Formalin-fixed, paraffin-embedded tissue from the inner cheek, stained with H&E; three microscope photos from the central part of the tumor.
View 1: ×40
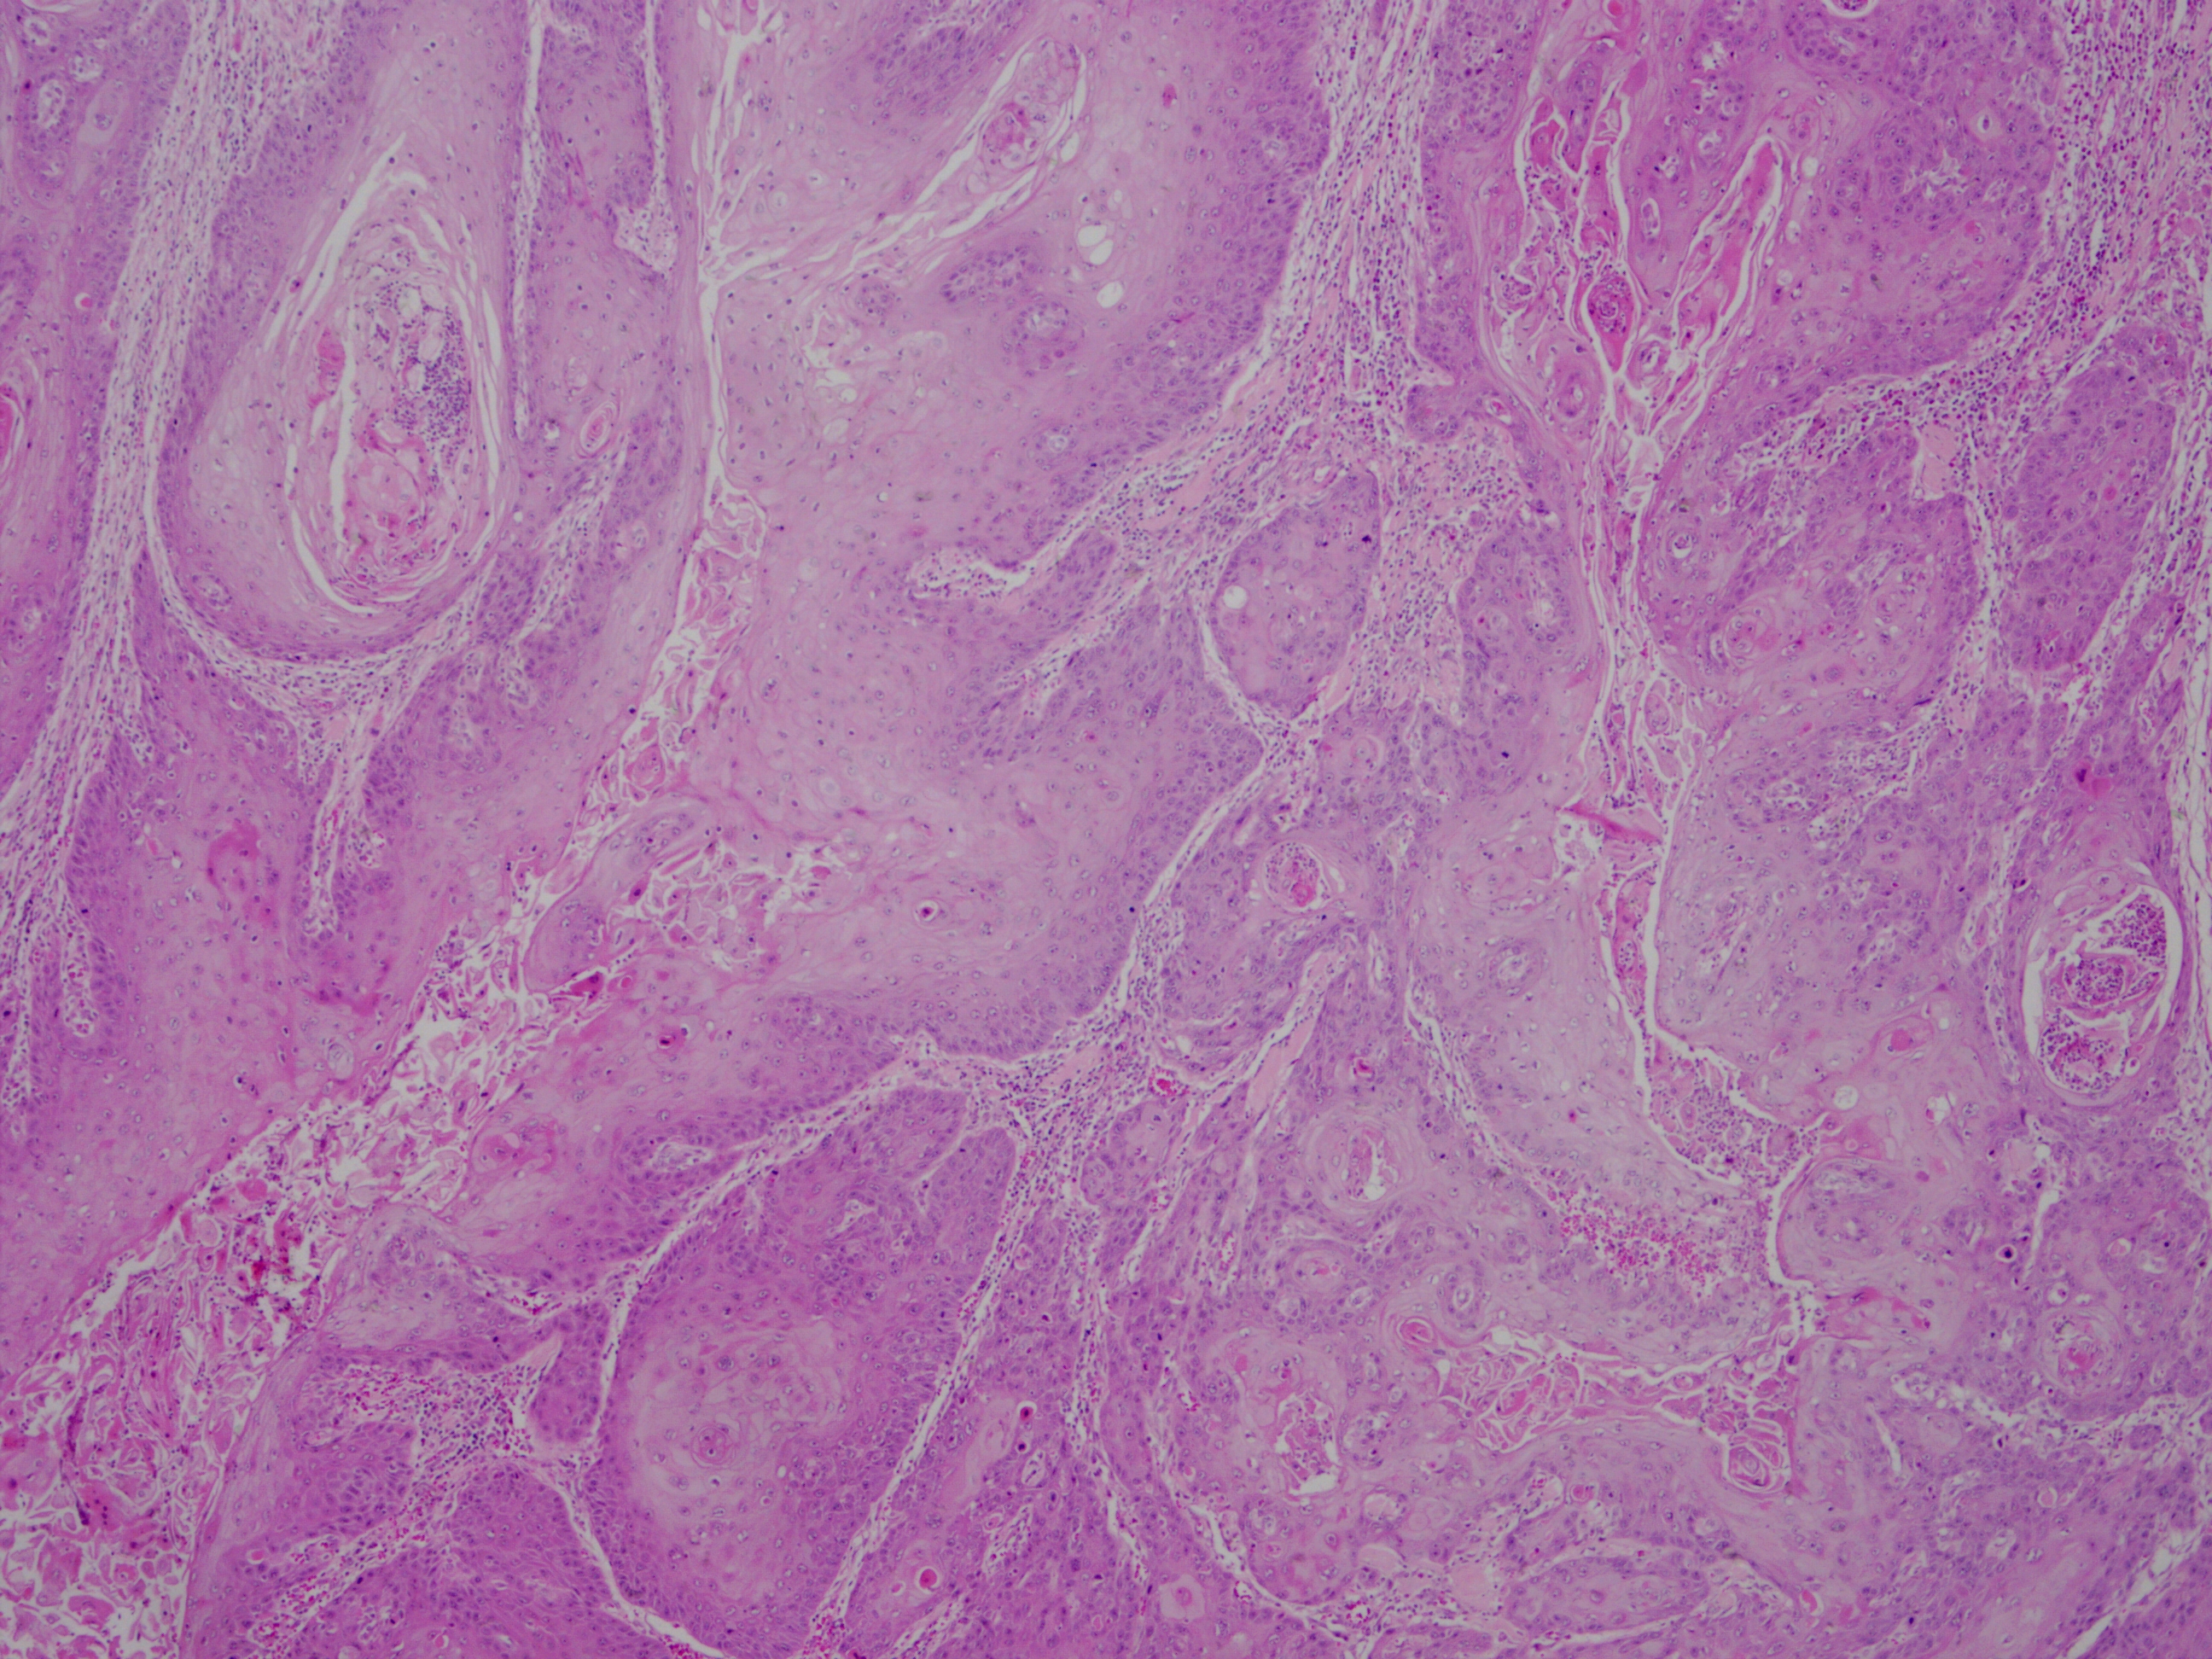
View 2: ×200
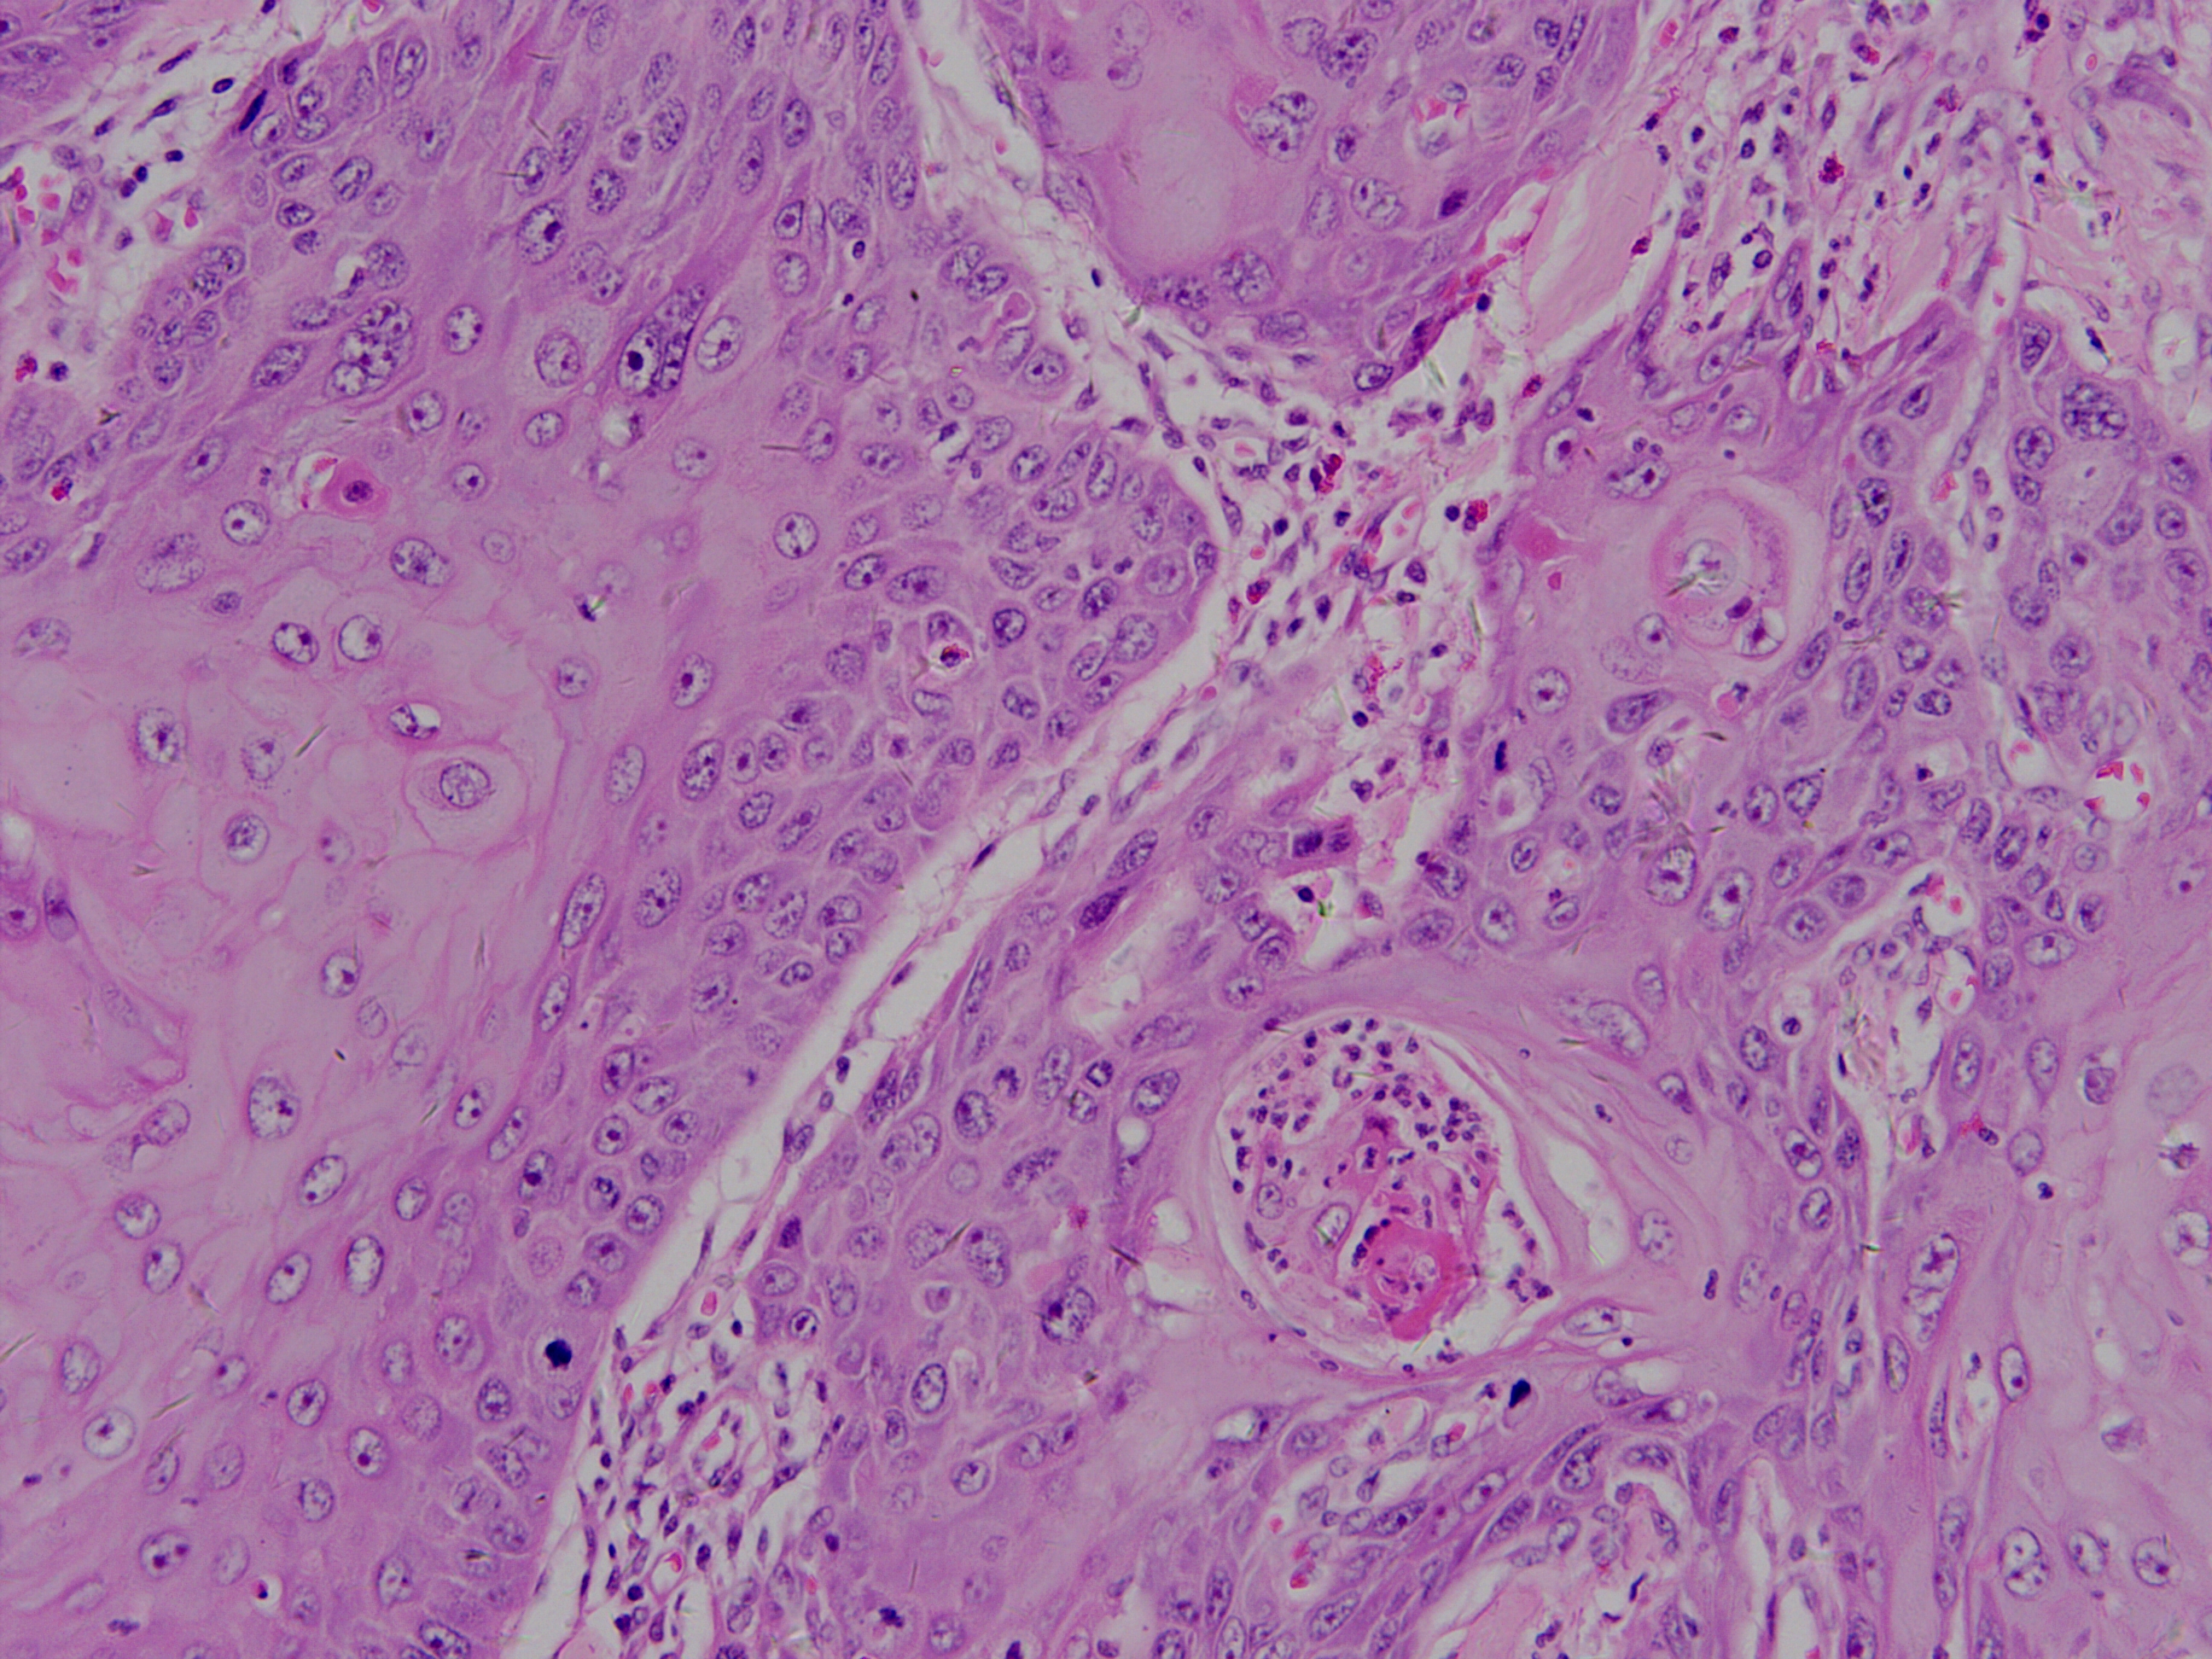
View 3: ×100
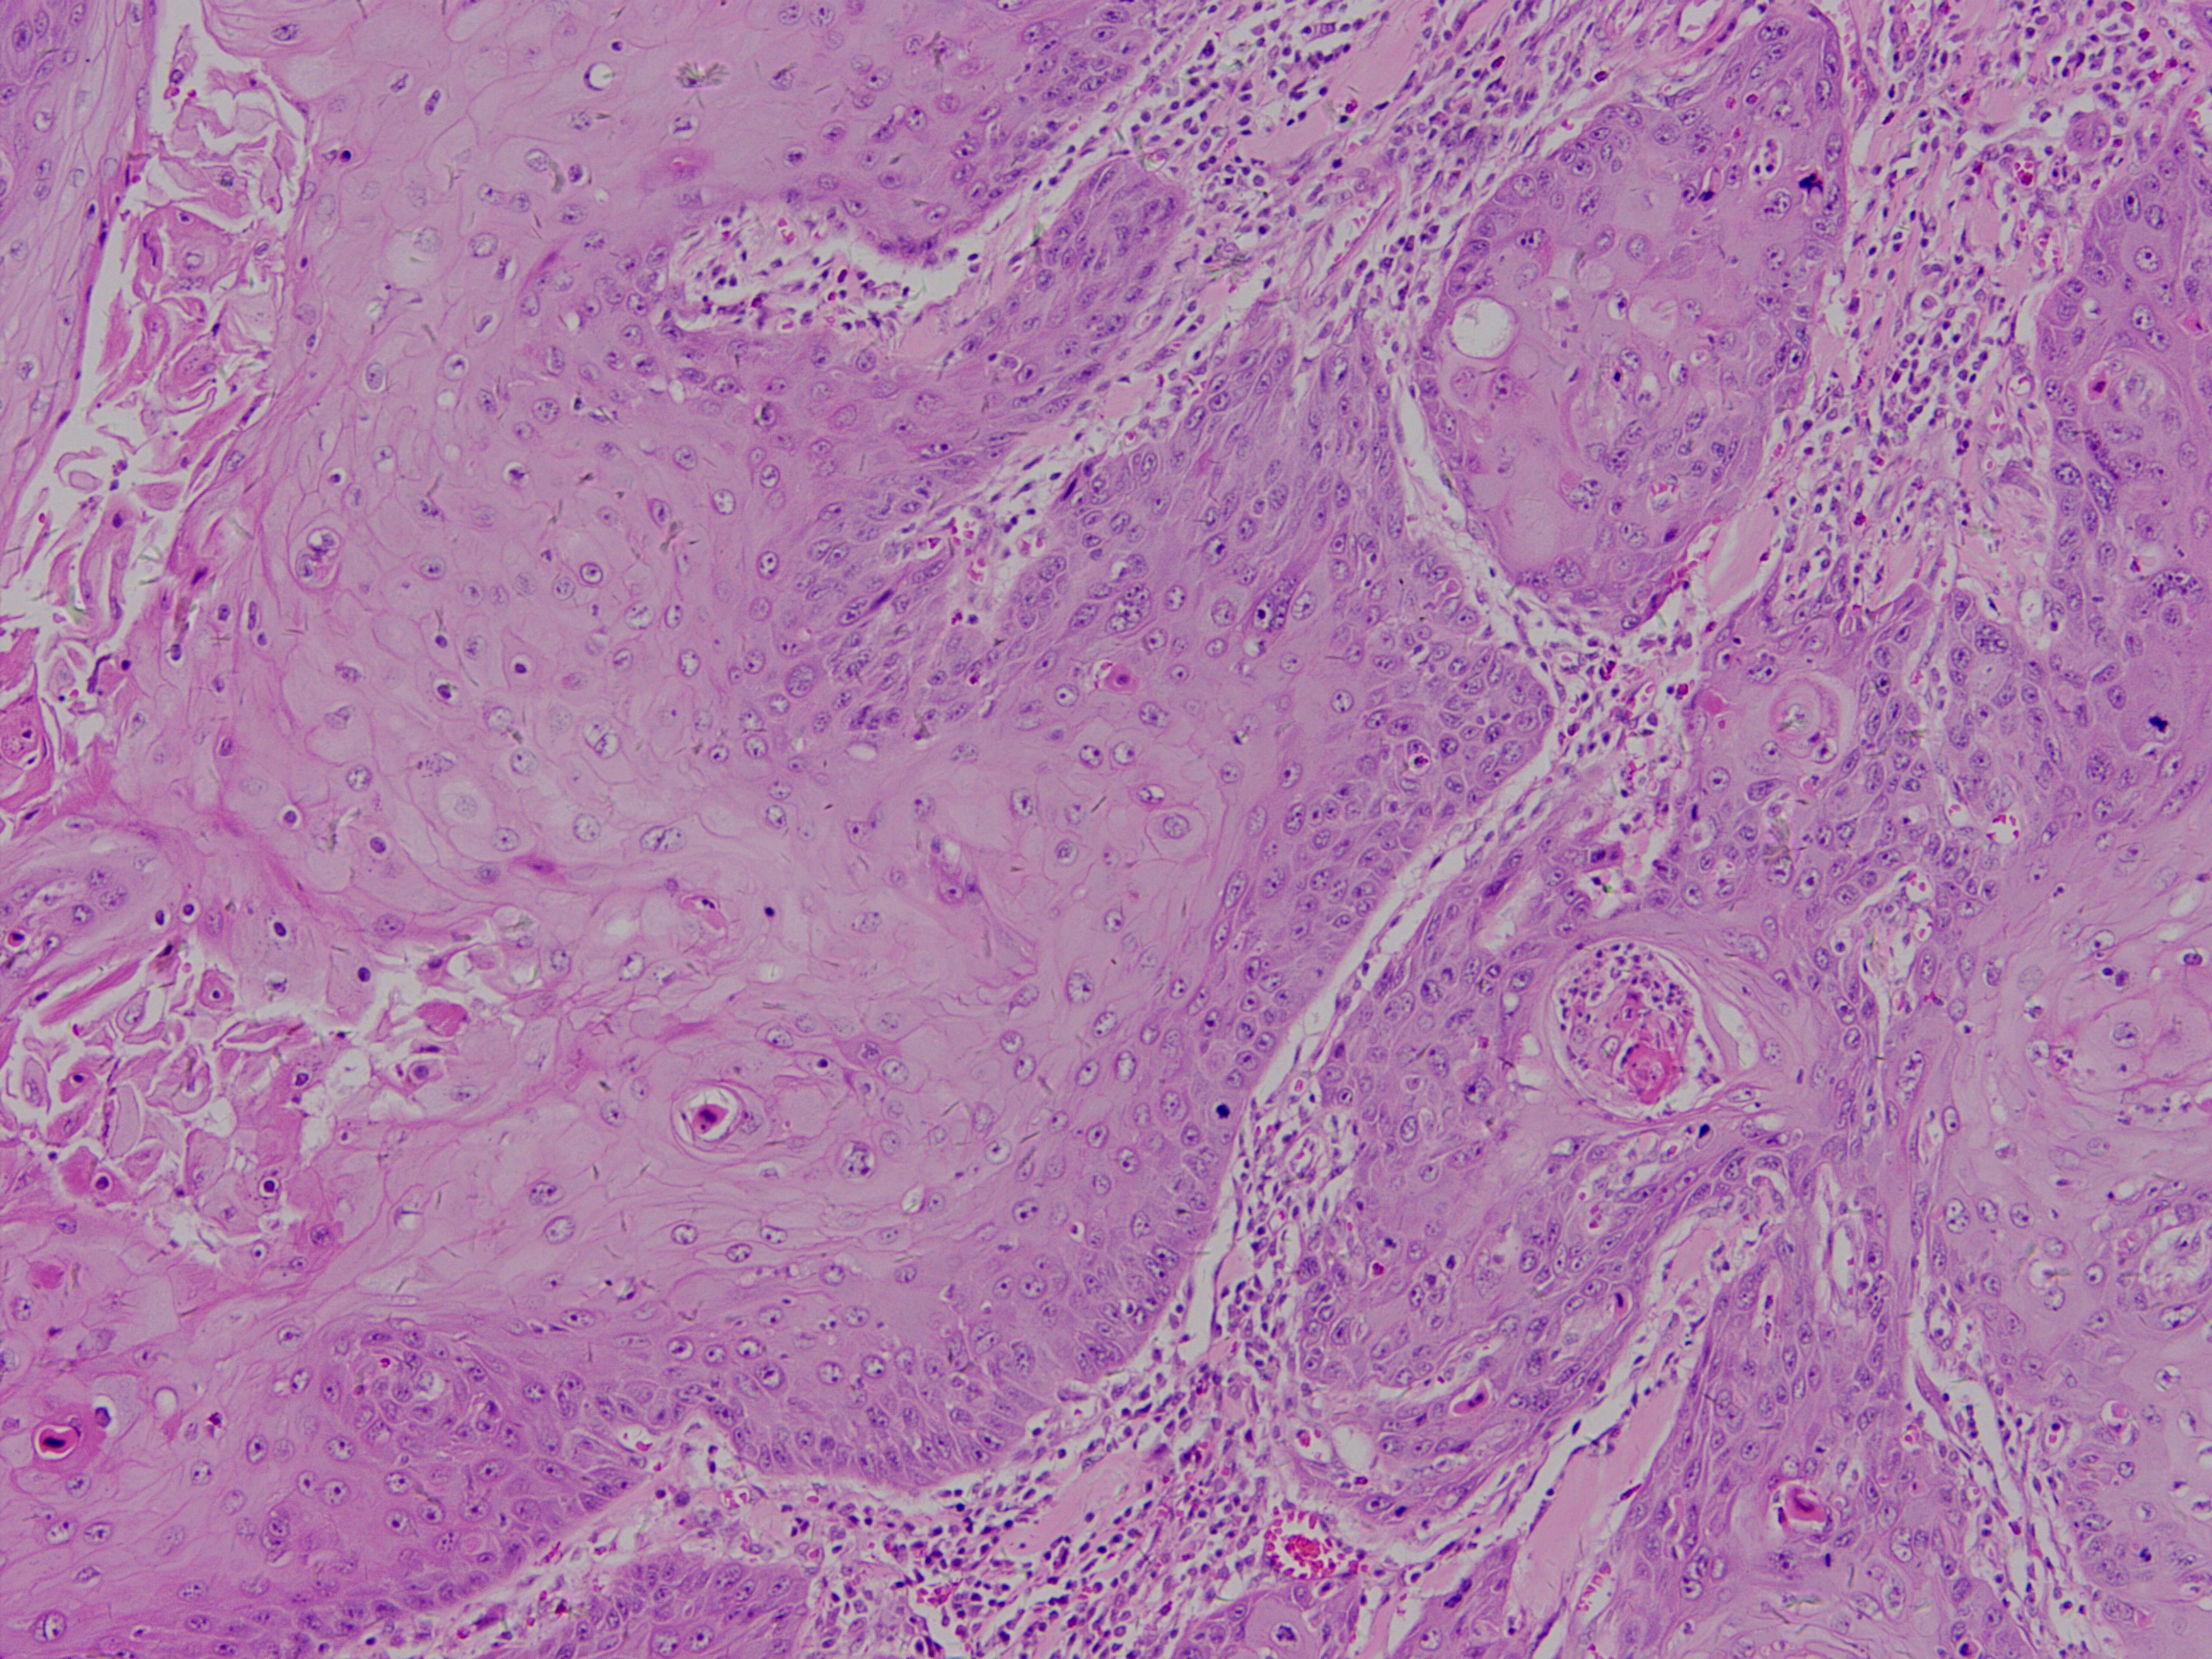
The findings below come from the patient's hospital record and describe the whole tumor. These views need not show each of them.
Pathology gave a diagnosis of squamous cell carcinoma (SCC), well differentiated. No evidence of vascular invasion, perineural invasion or regional lymph node metastasis is recorded. The resection margin was negative.